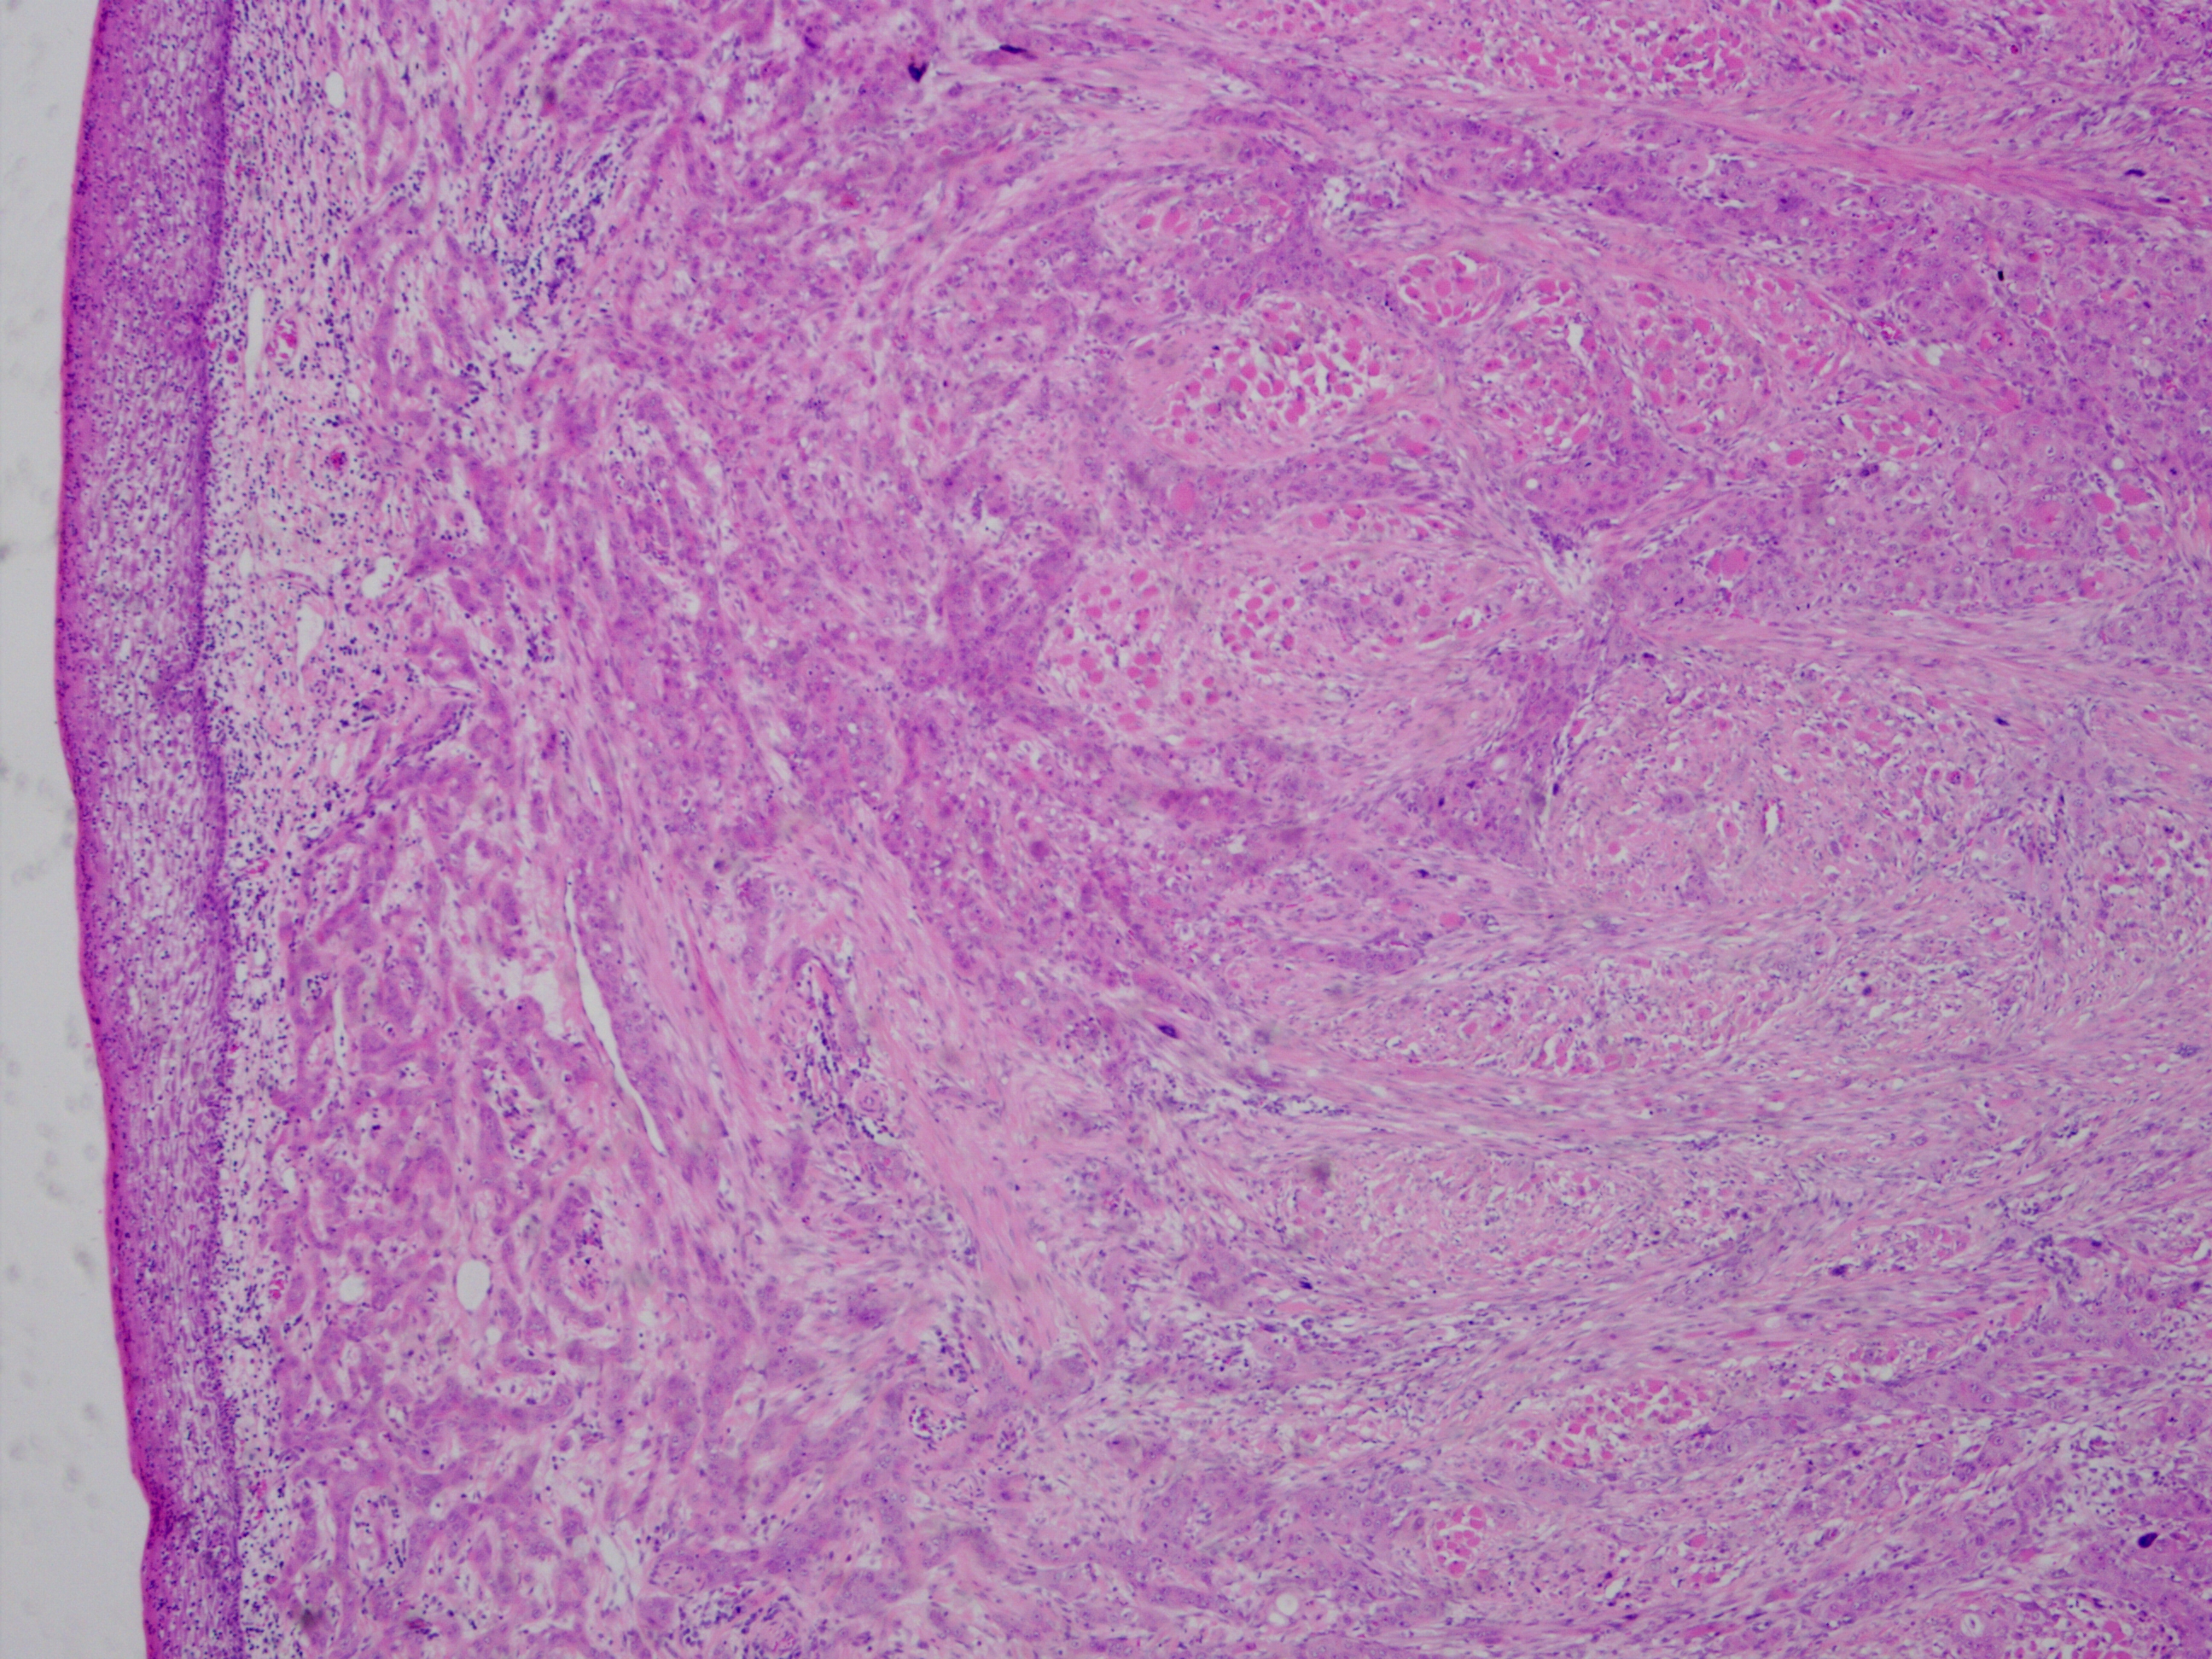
Image 1: H&E stain, original magnification ×40.
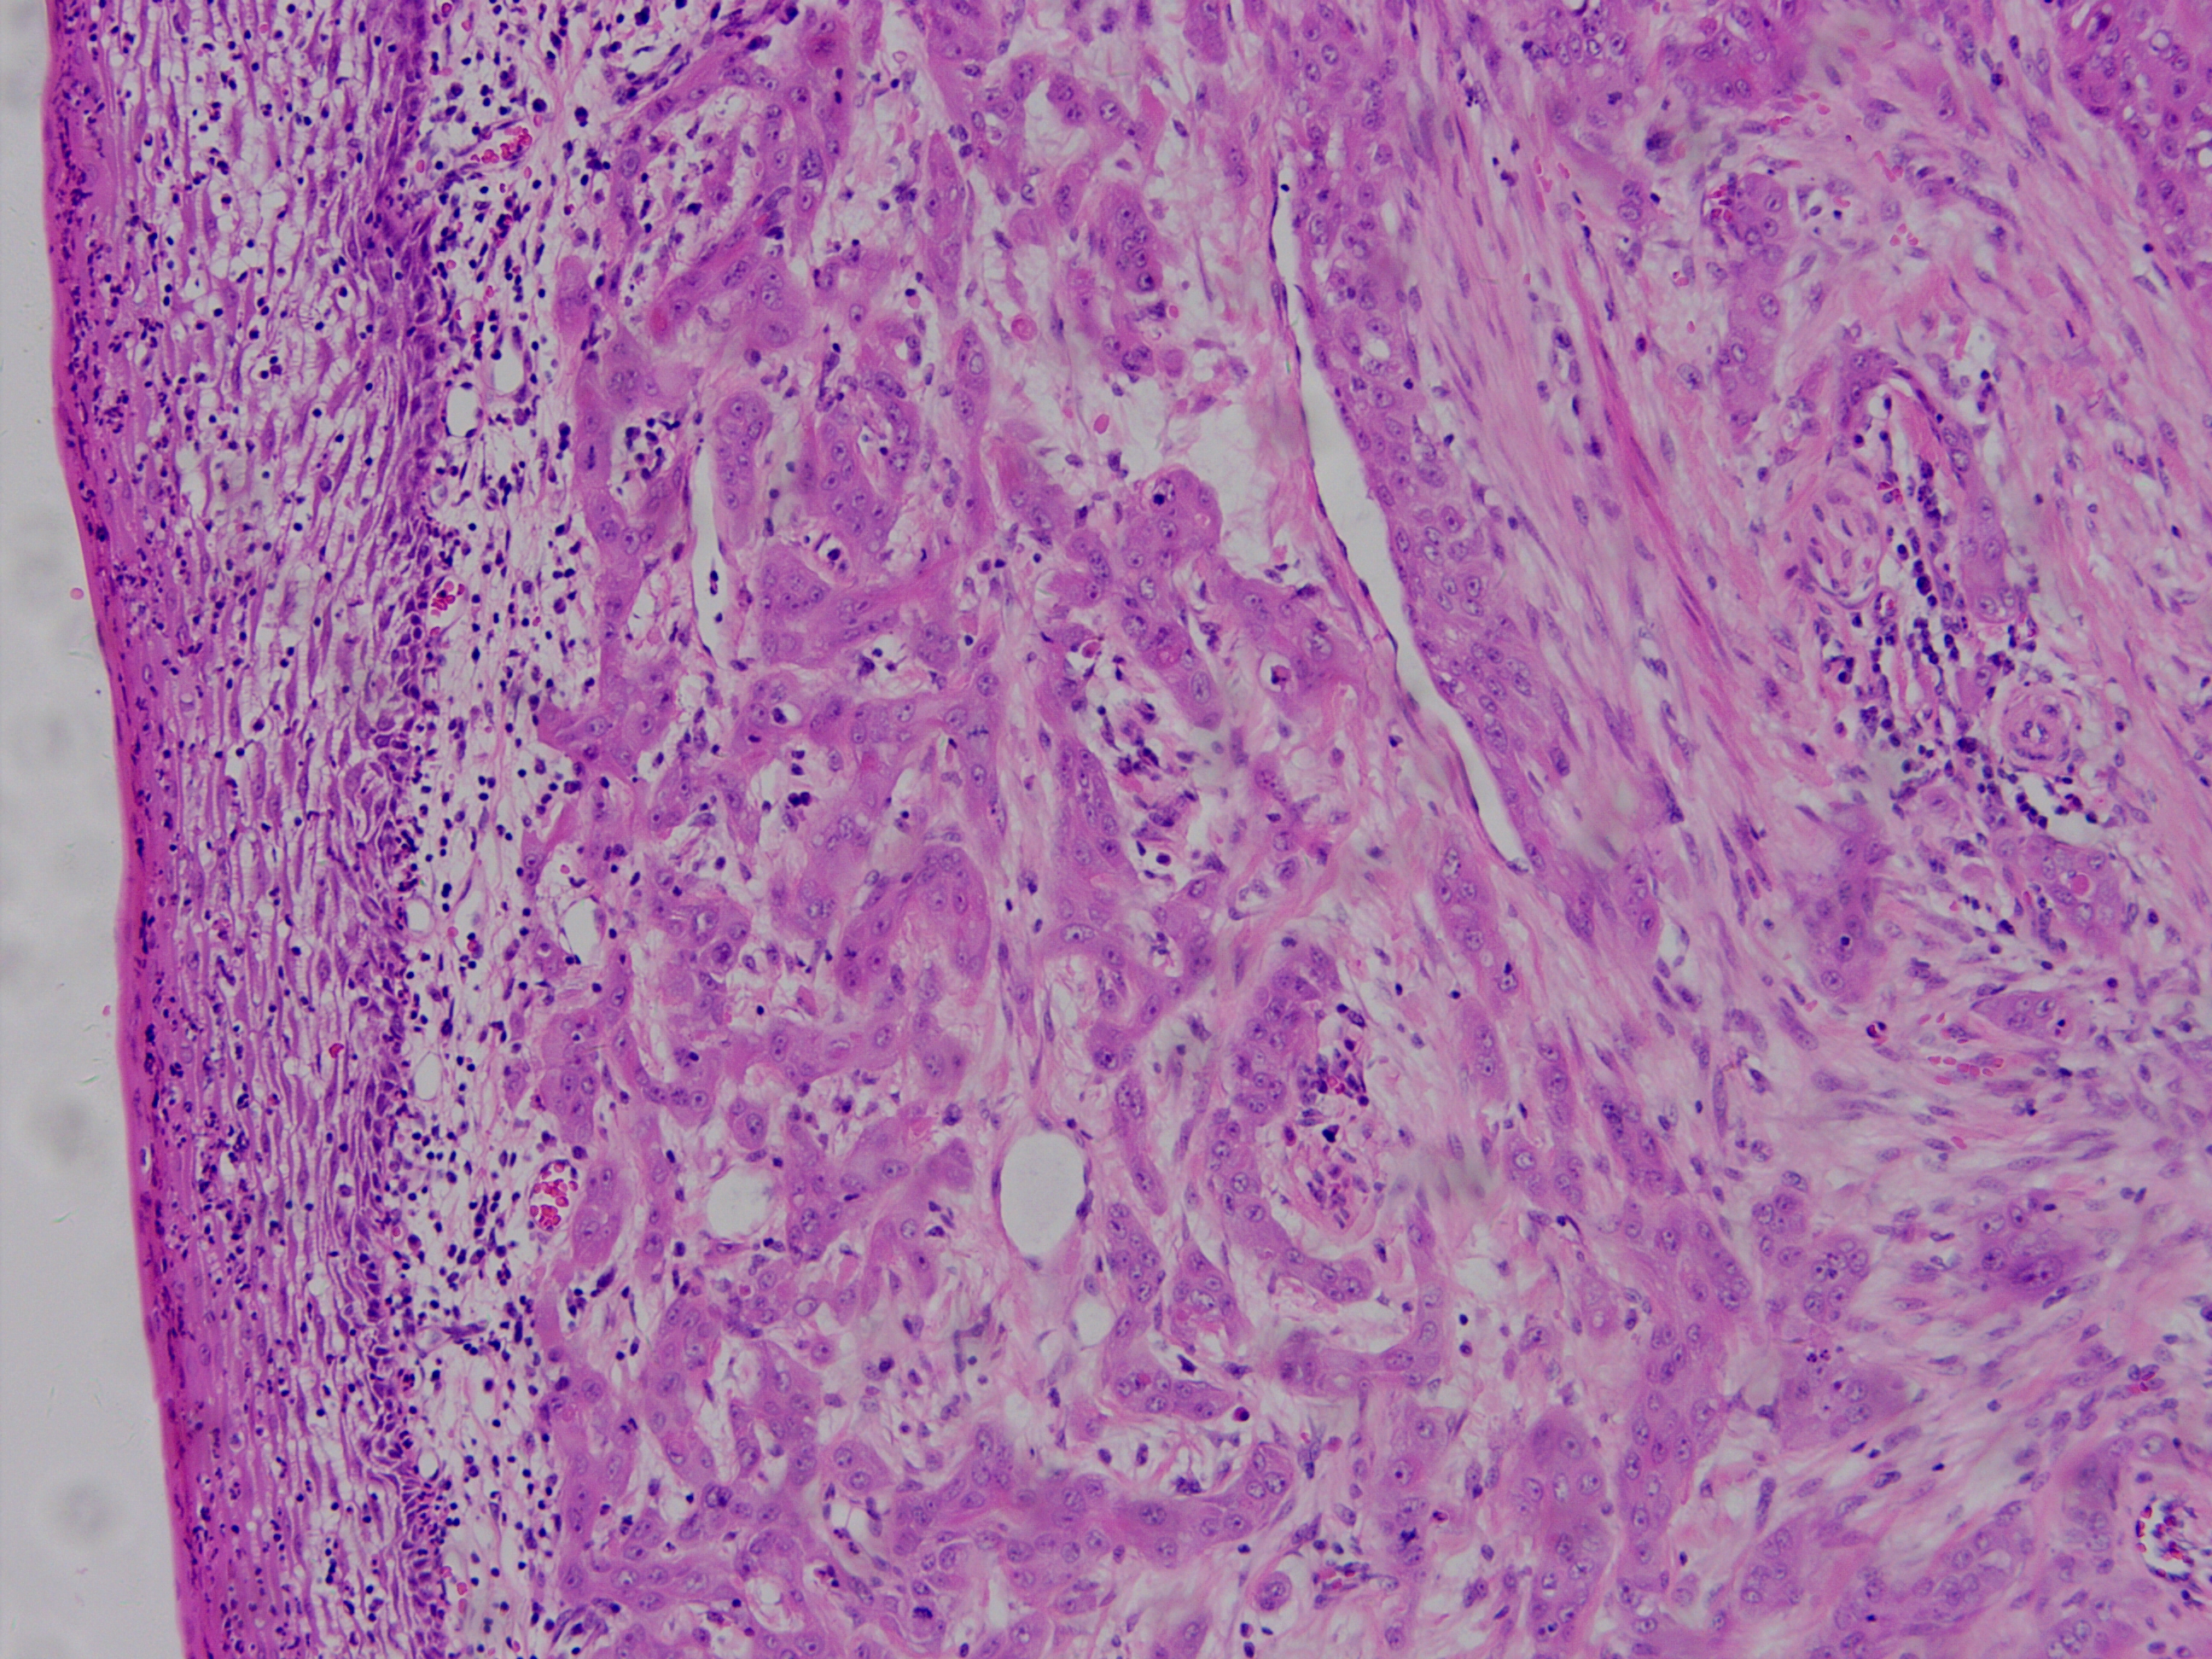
Image 2: H&E stain, original magnification ×100.
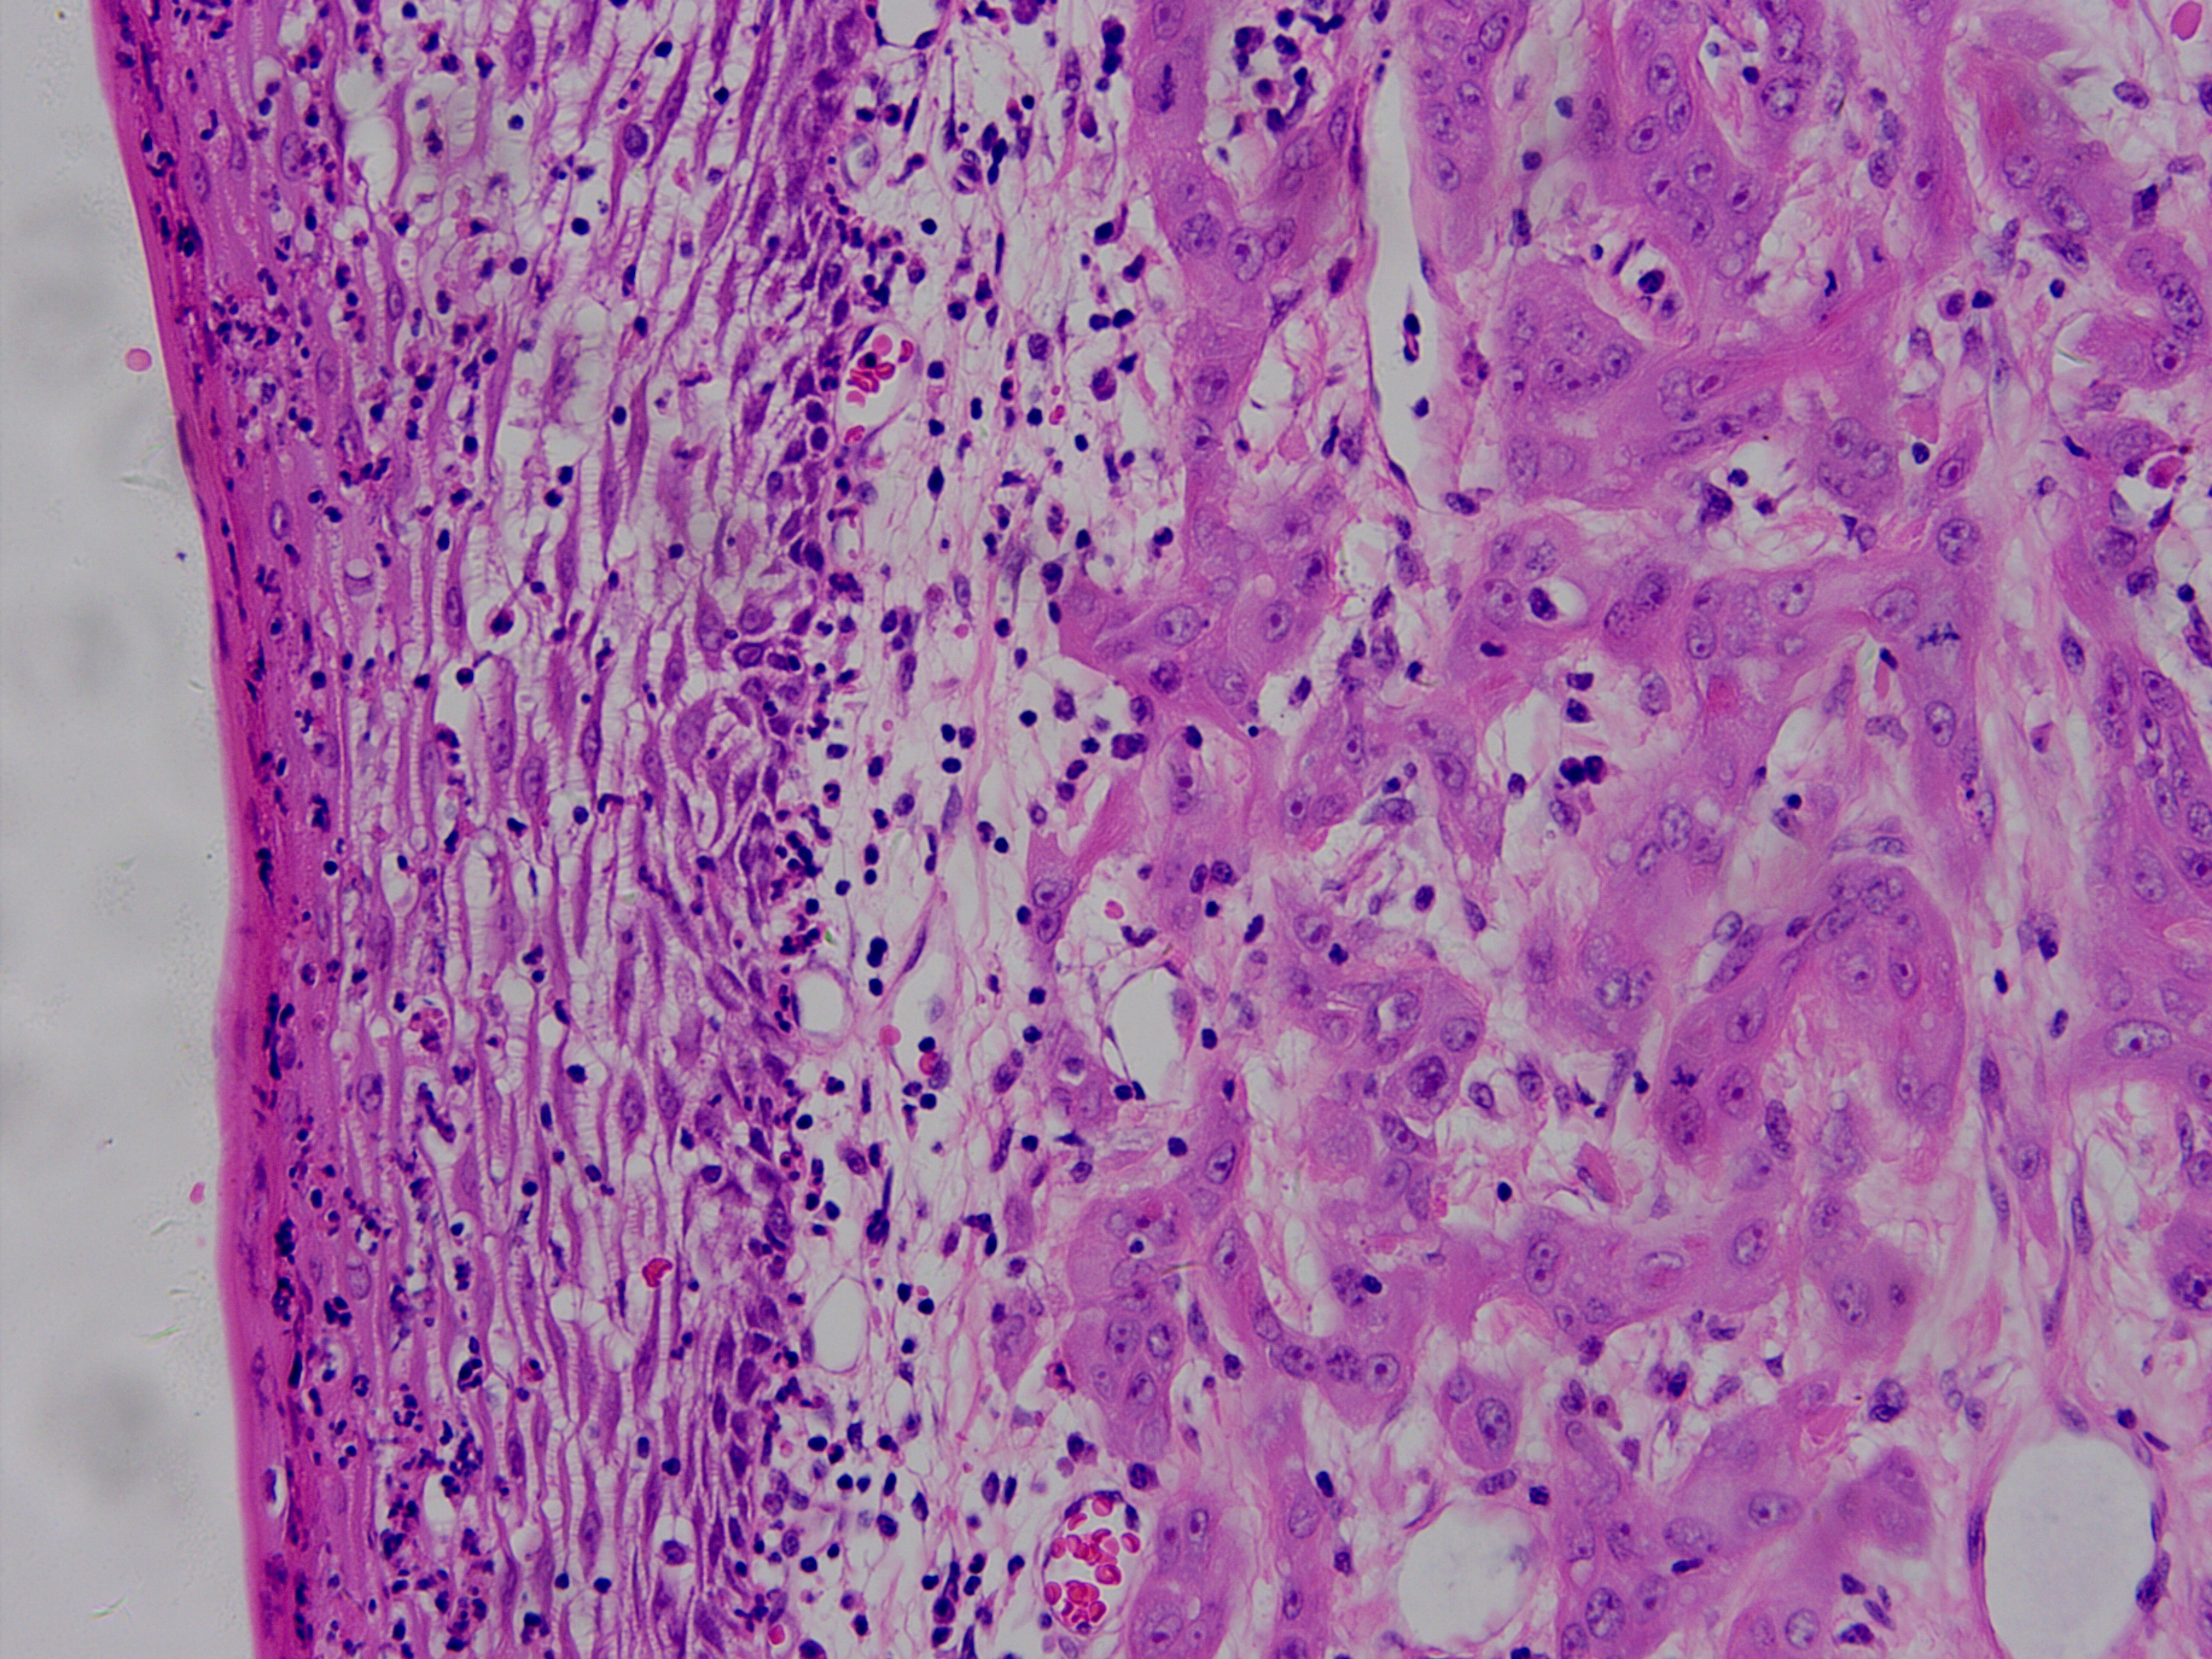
Image 3: H&E stain, original magnification ×200.
H&E section from the tongue showing the lesion.
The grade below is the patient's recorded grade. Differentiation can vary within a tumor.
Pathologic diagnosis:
Oral squamous cell carcinoma, moderately differentiated.